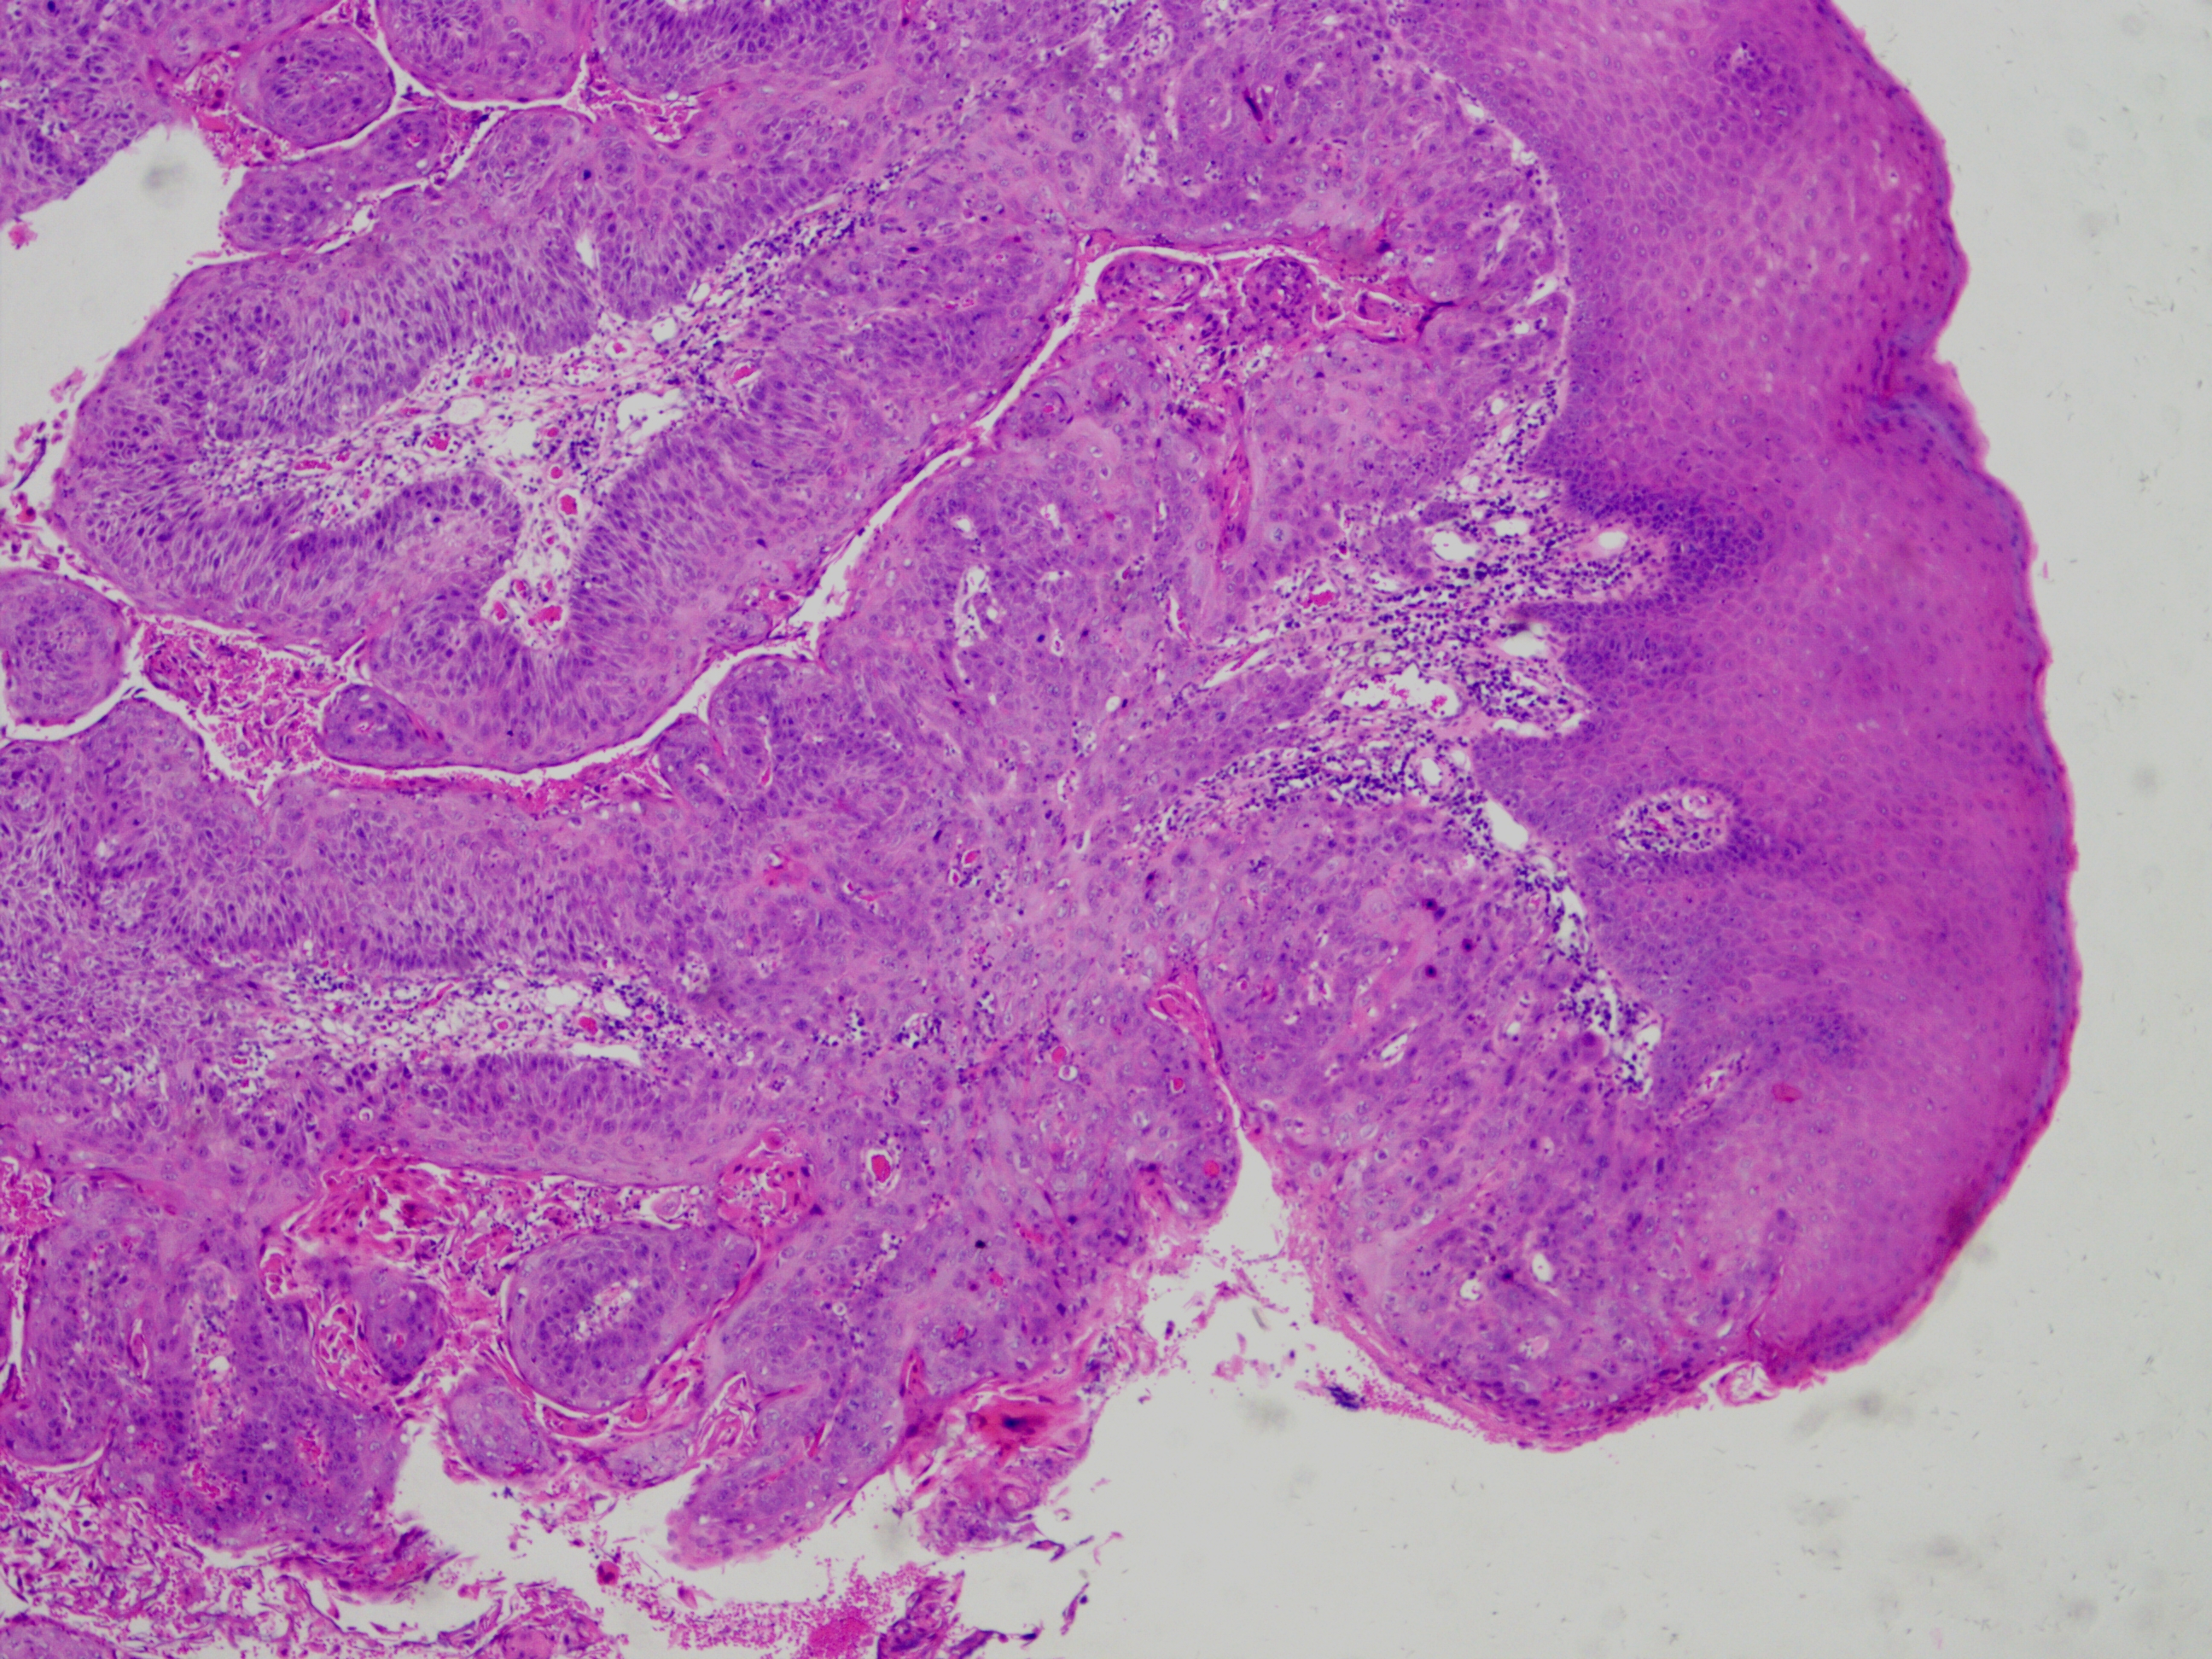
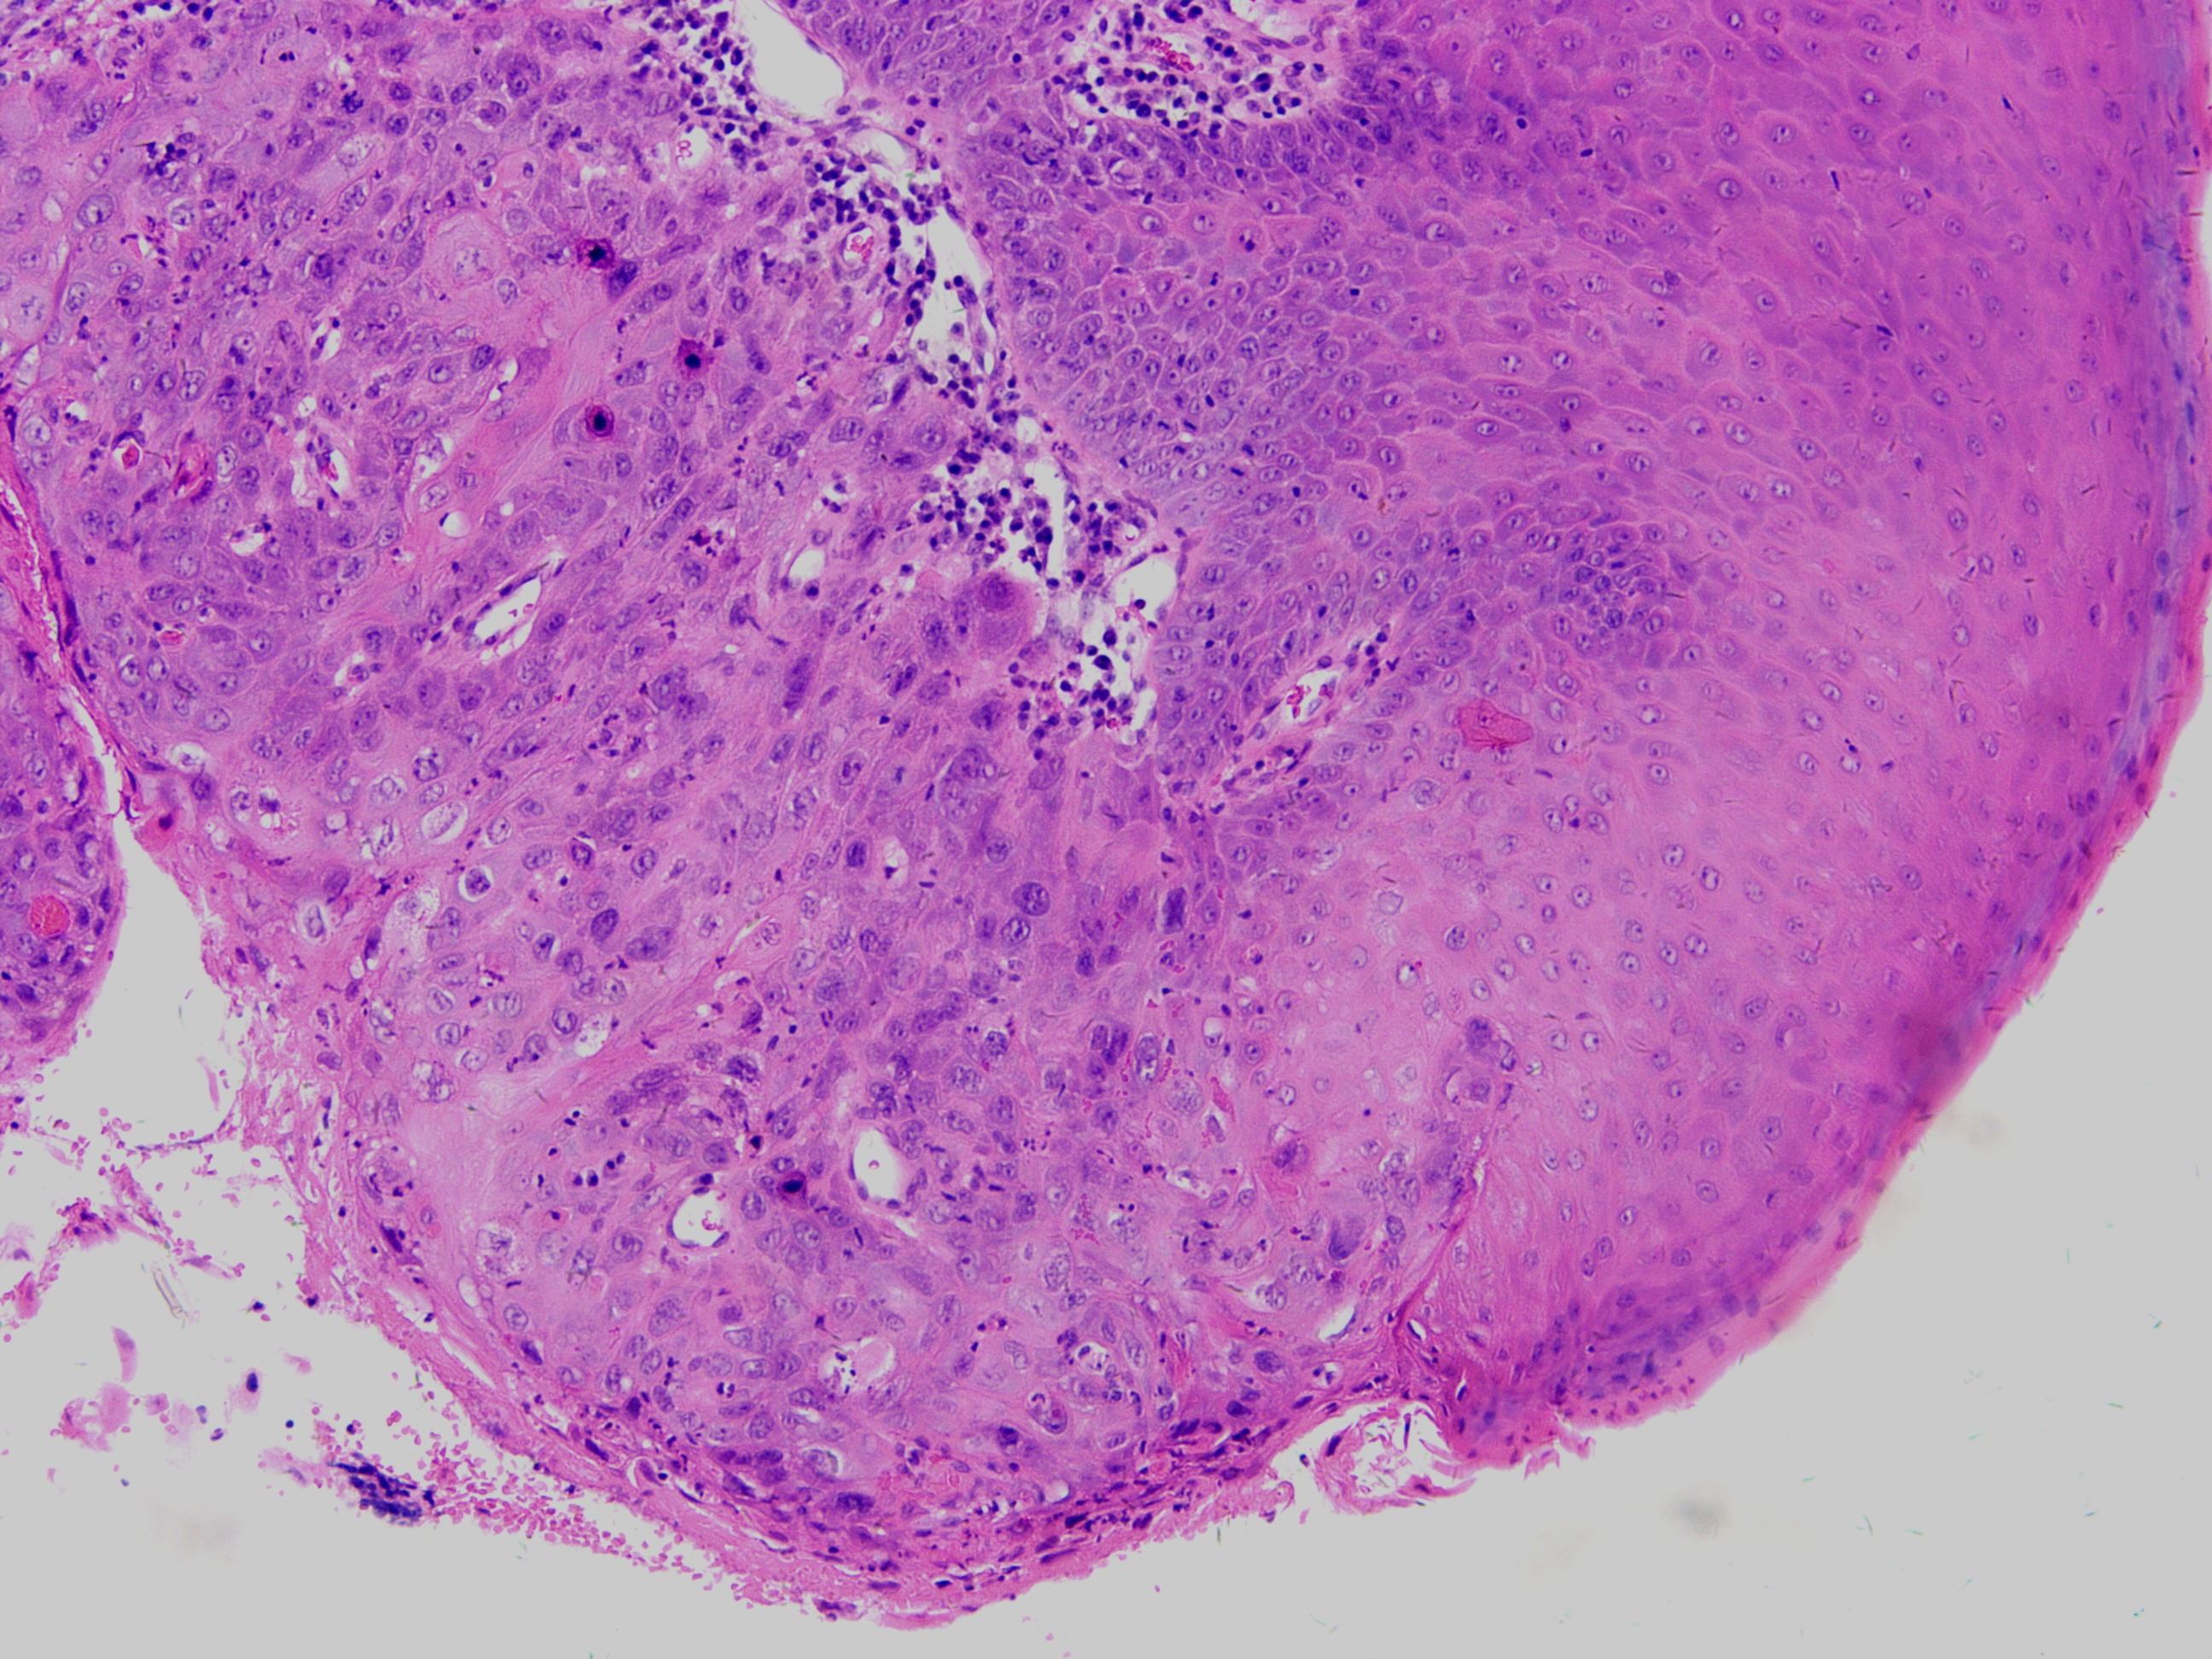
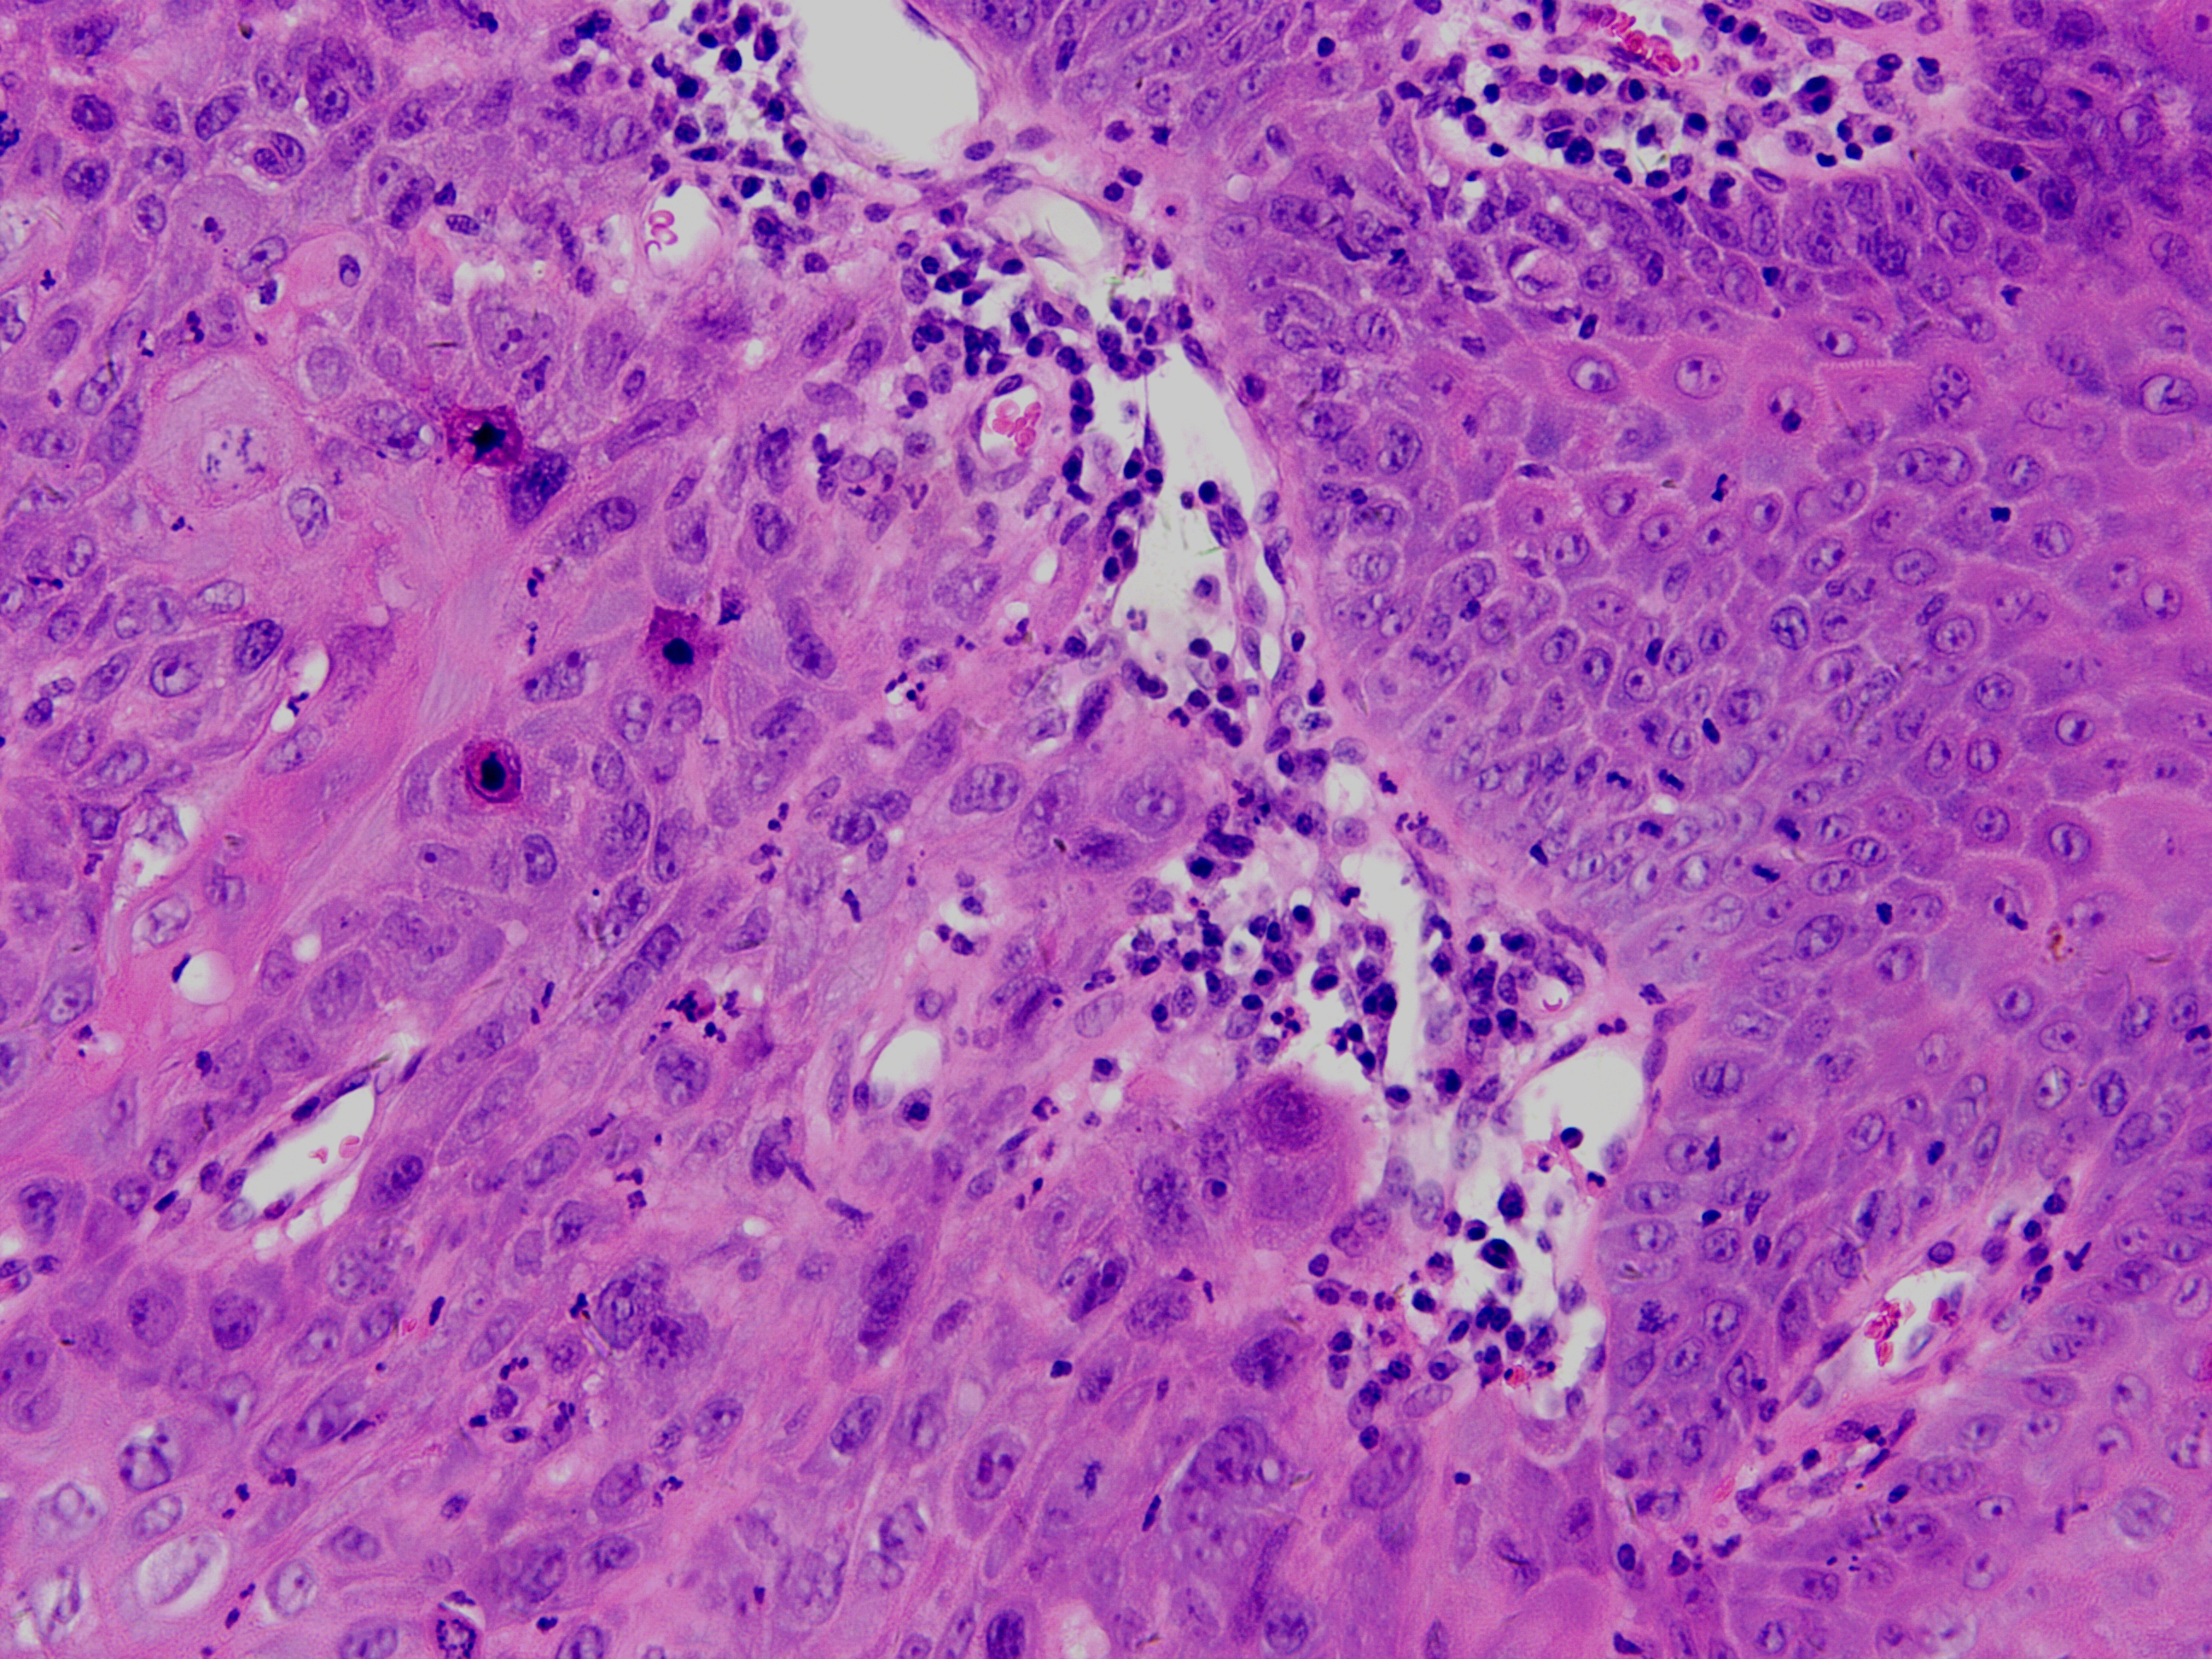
Three microscope photos at ×40, ×100 and ×200, in that order: a lesion removed from the inner cheek, stained with H&E, showing the tumor.
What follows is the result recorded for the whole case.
The recorded diagnosis is squamous cell carcinoma, moderately differentiated.